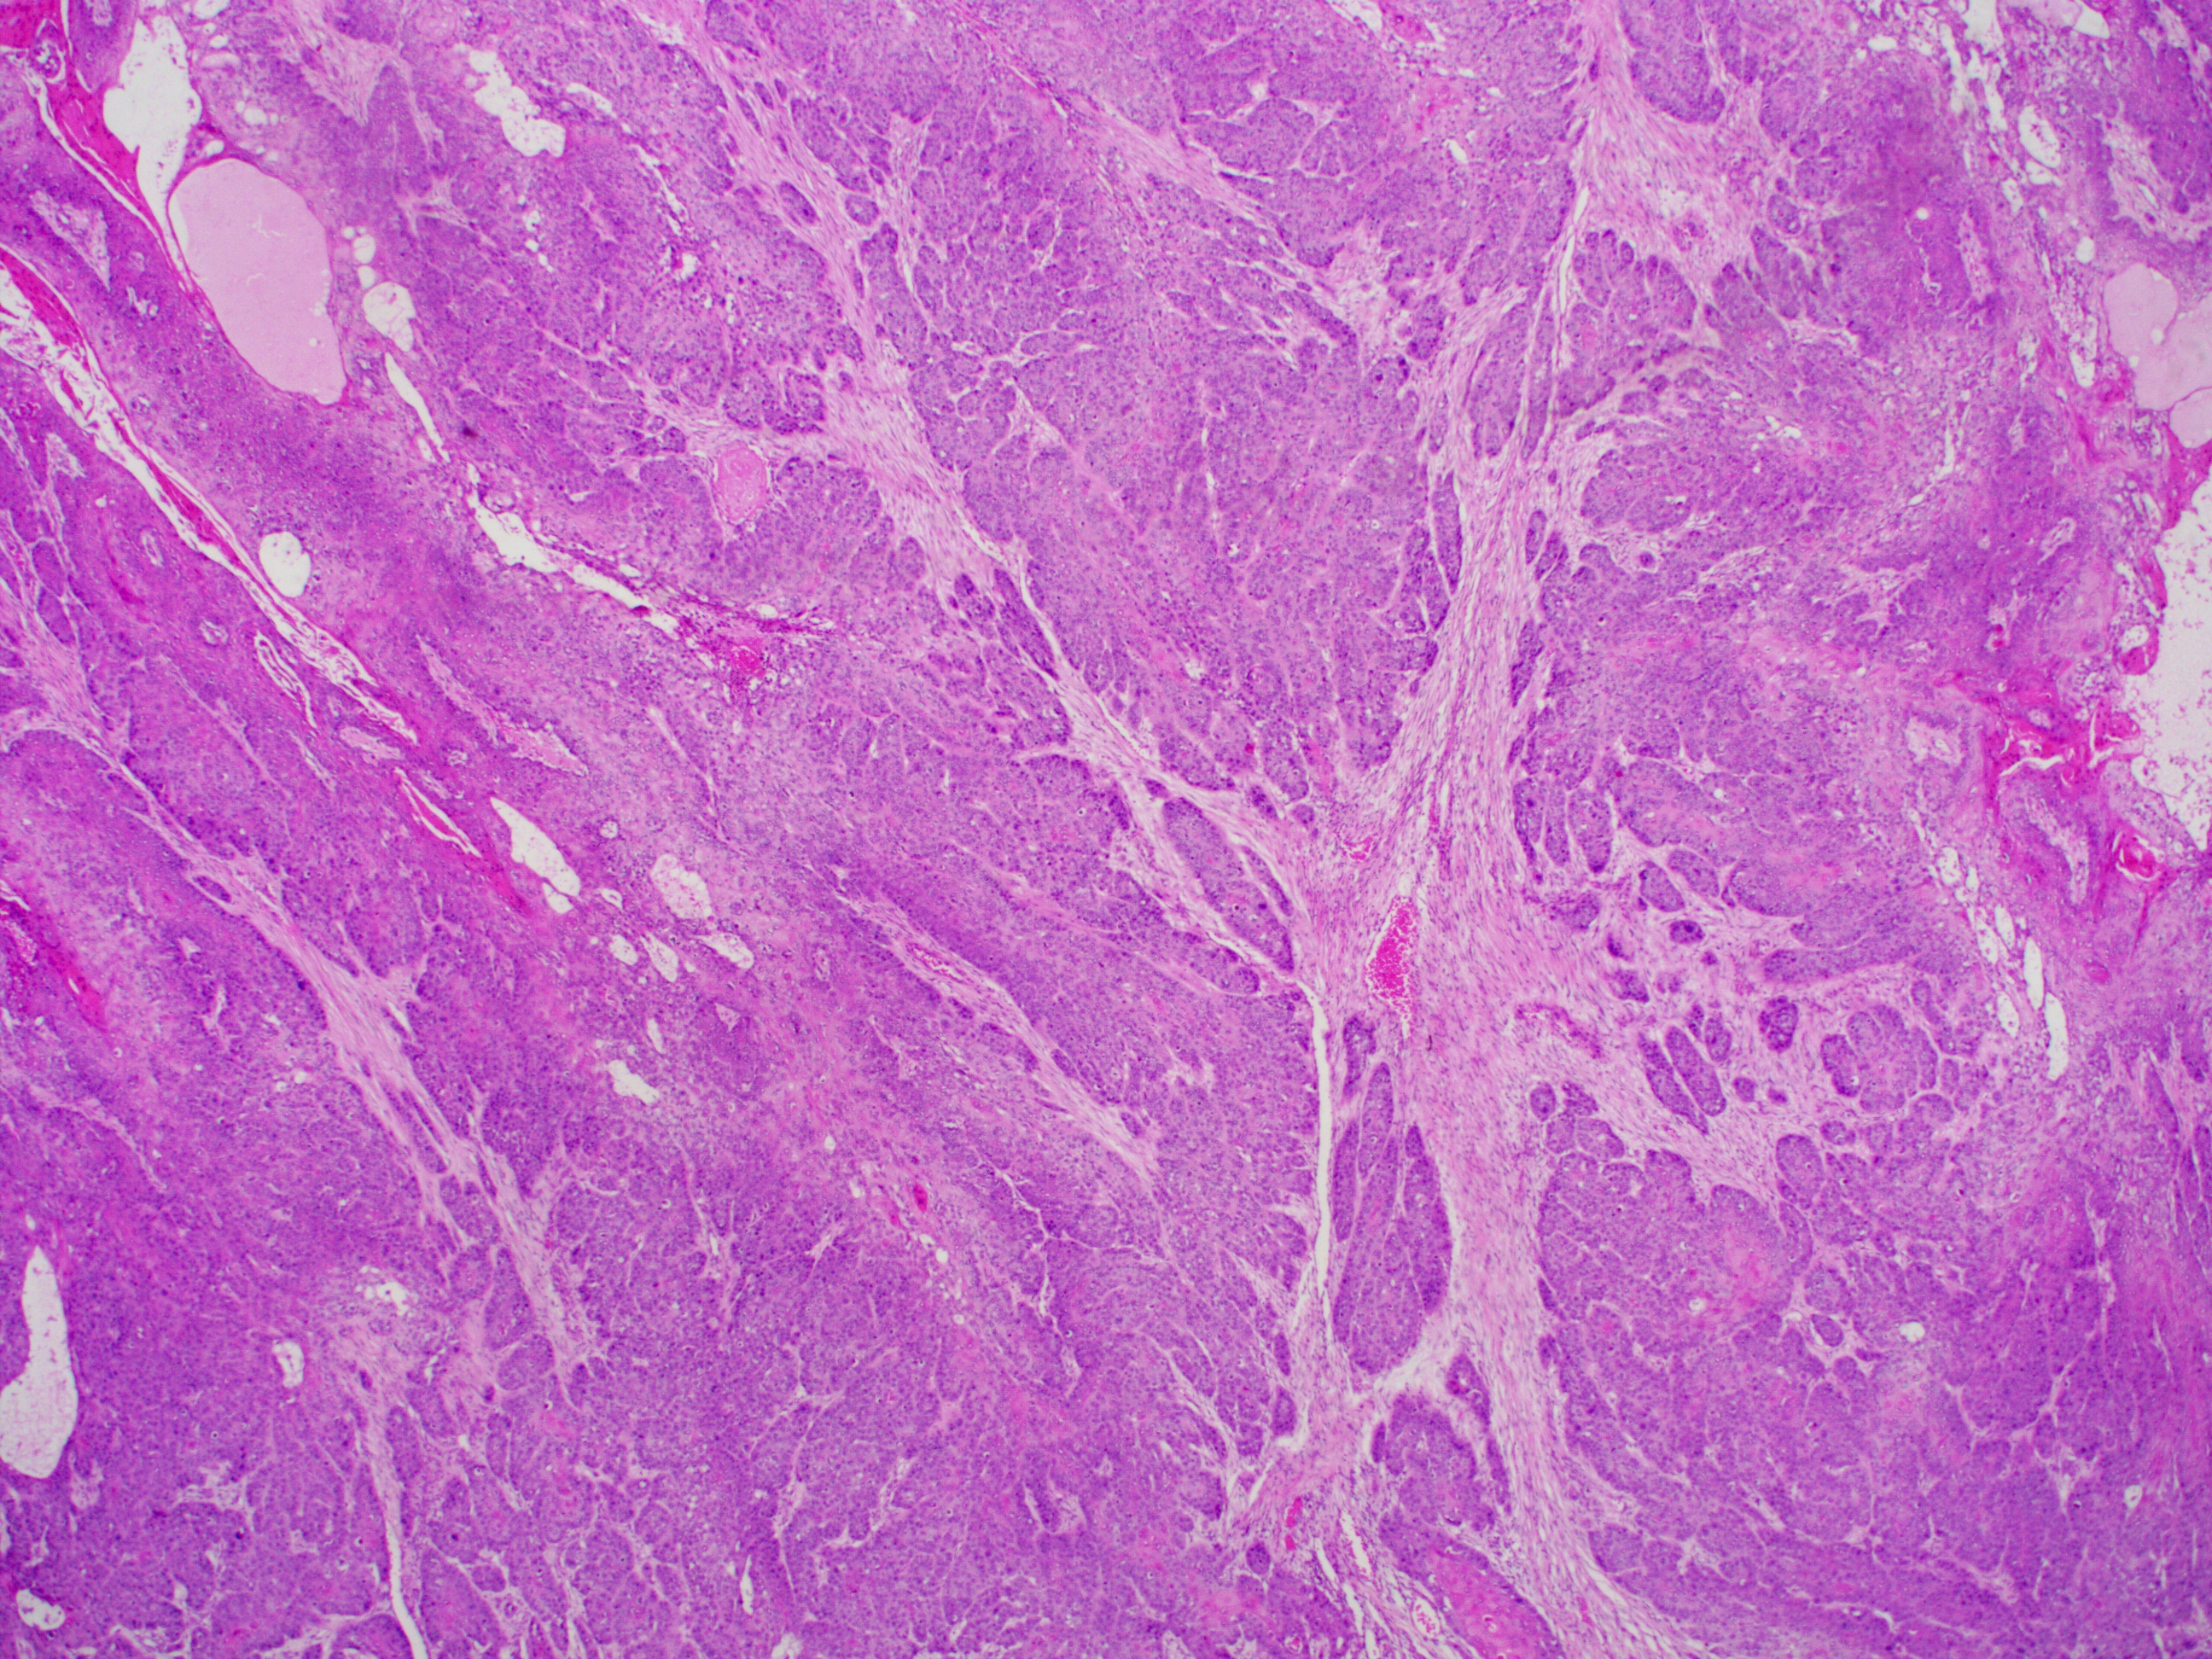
Image 1: H&E stain, total magnification 20×.
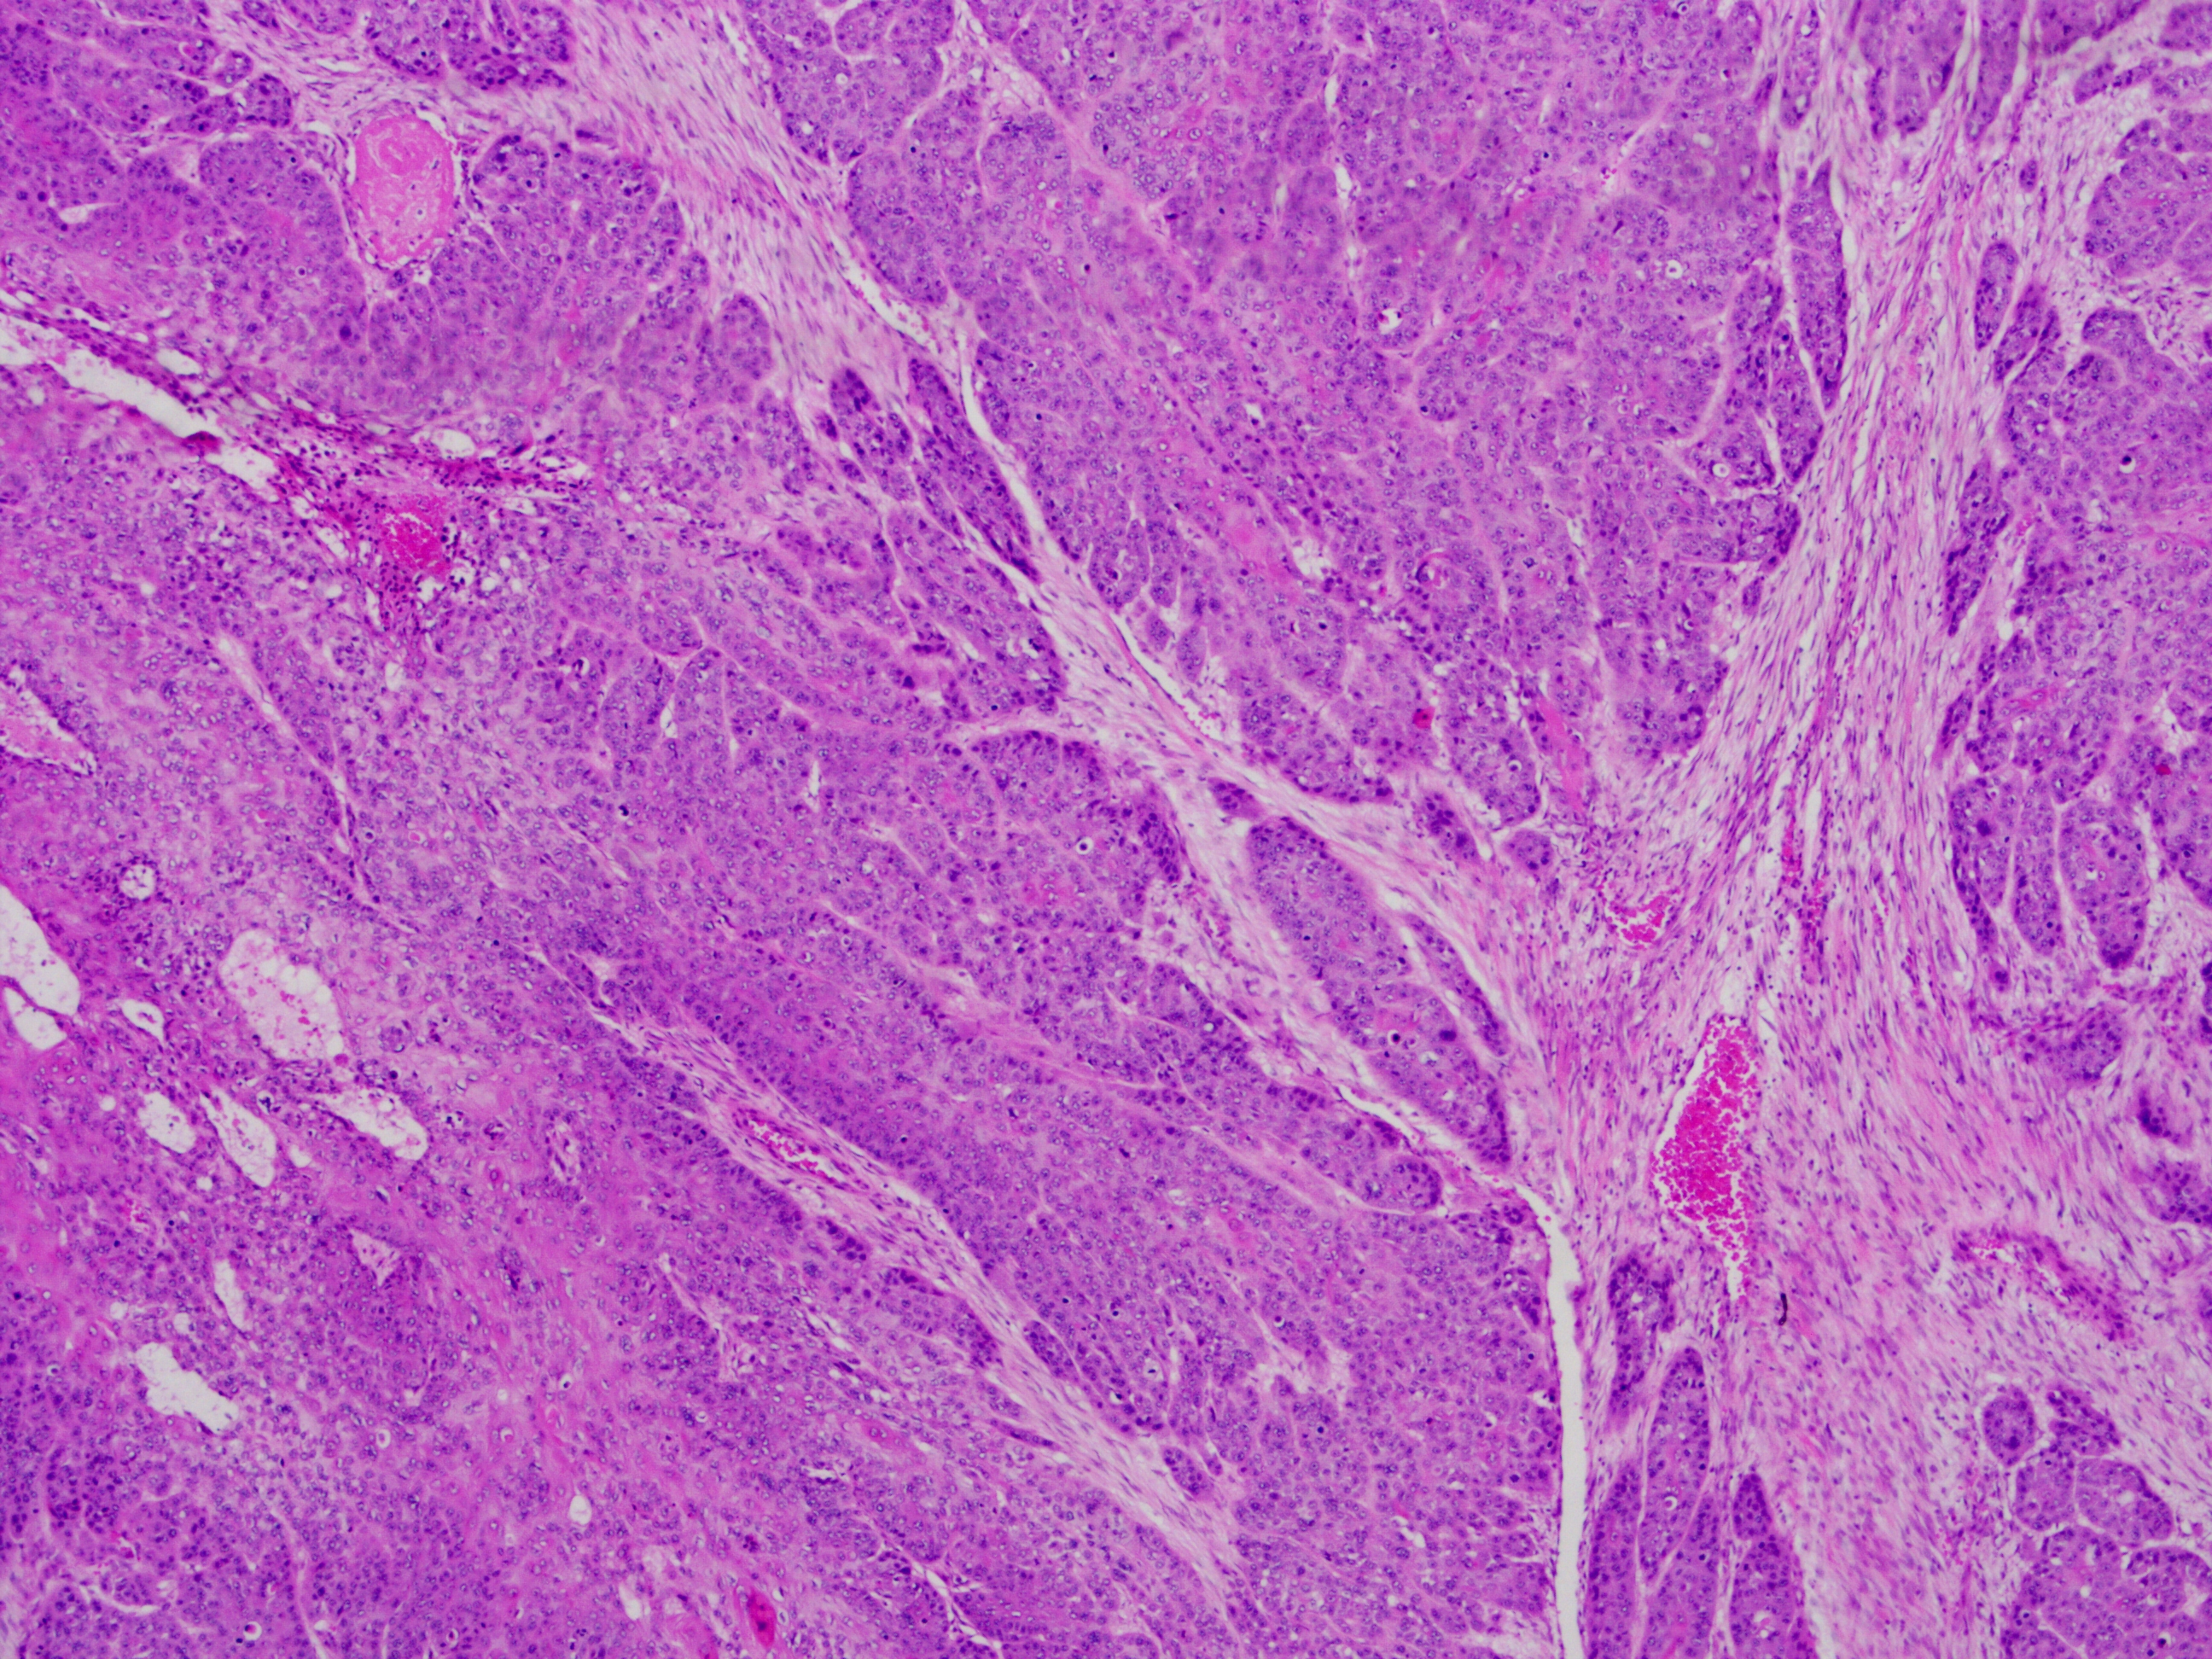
Image 2: H&E stain, total magnification 40×.
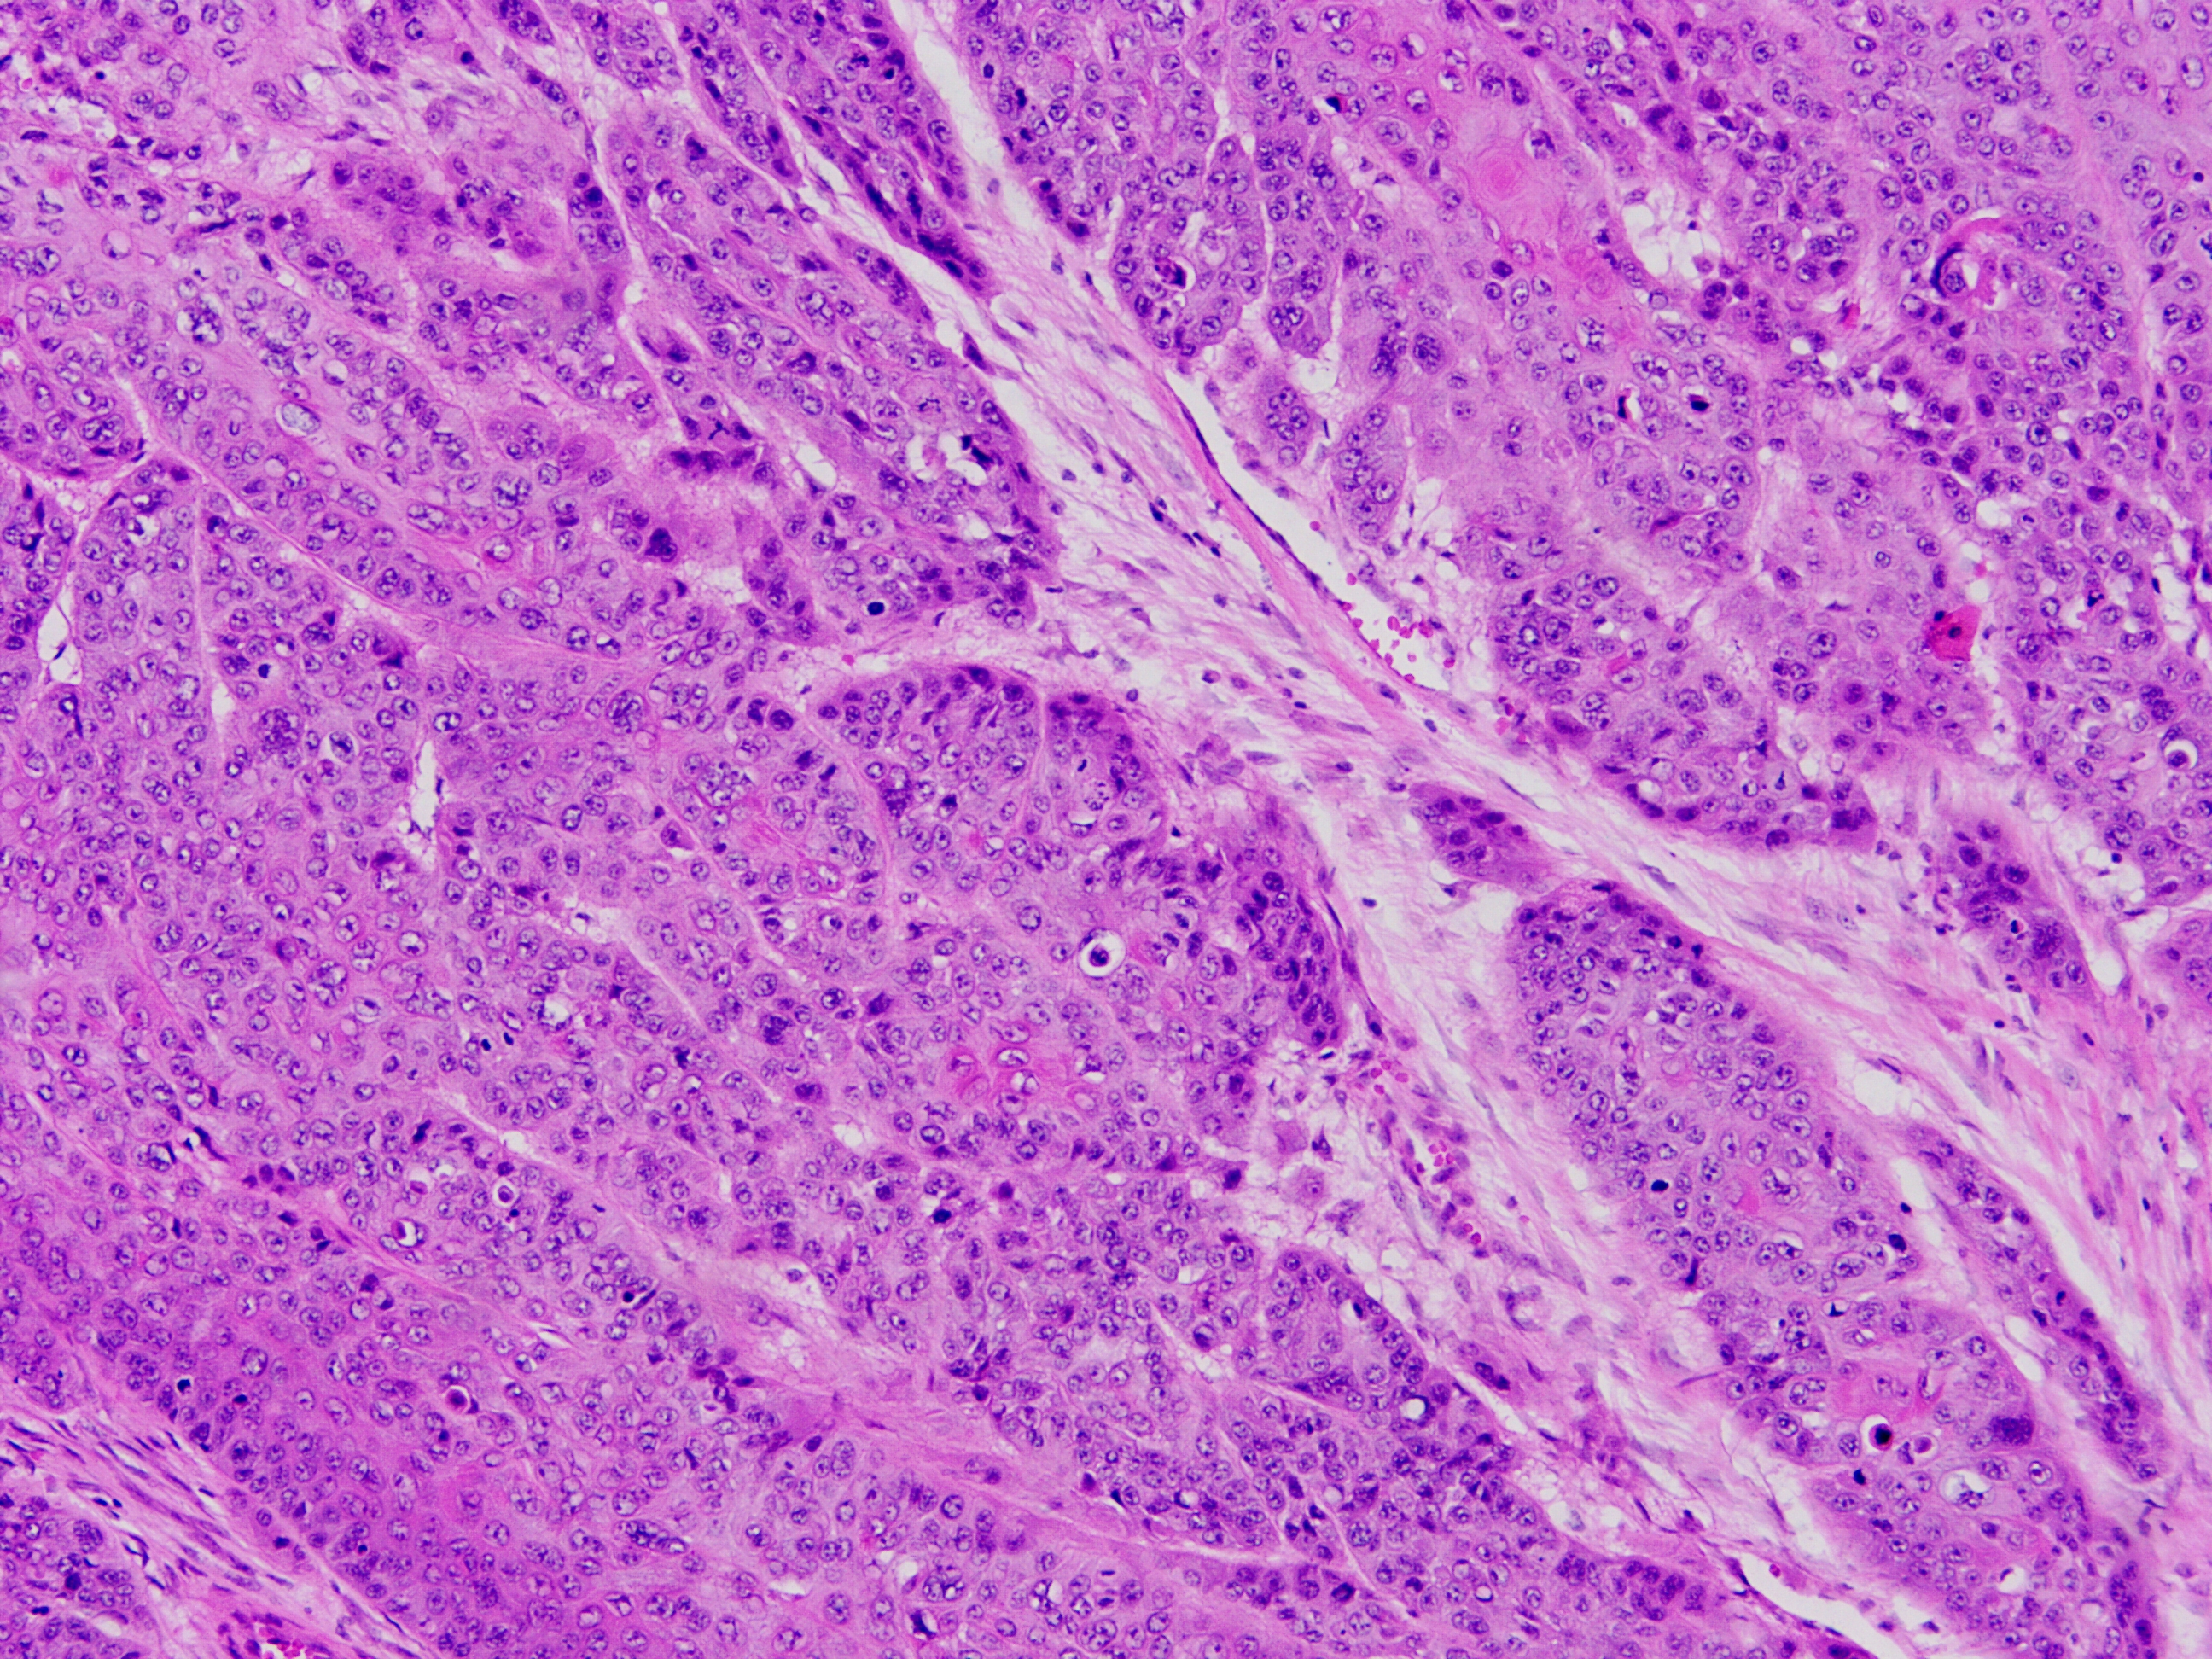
Image 3: H&E stain, total magnification 100×.
Light microscopy, hematoxylin and eosin stain, tissue from the tongue. In view is the tumor core.
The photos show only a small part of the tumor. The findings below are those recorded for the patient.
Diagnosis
Moderately differentiated squamous cell carcinoma of the tongue.
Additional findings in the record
No evidence of vascular invasion, perineural invasion or regional lymph node metastasis is recorded. The resection margin was clear of tumor.